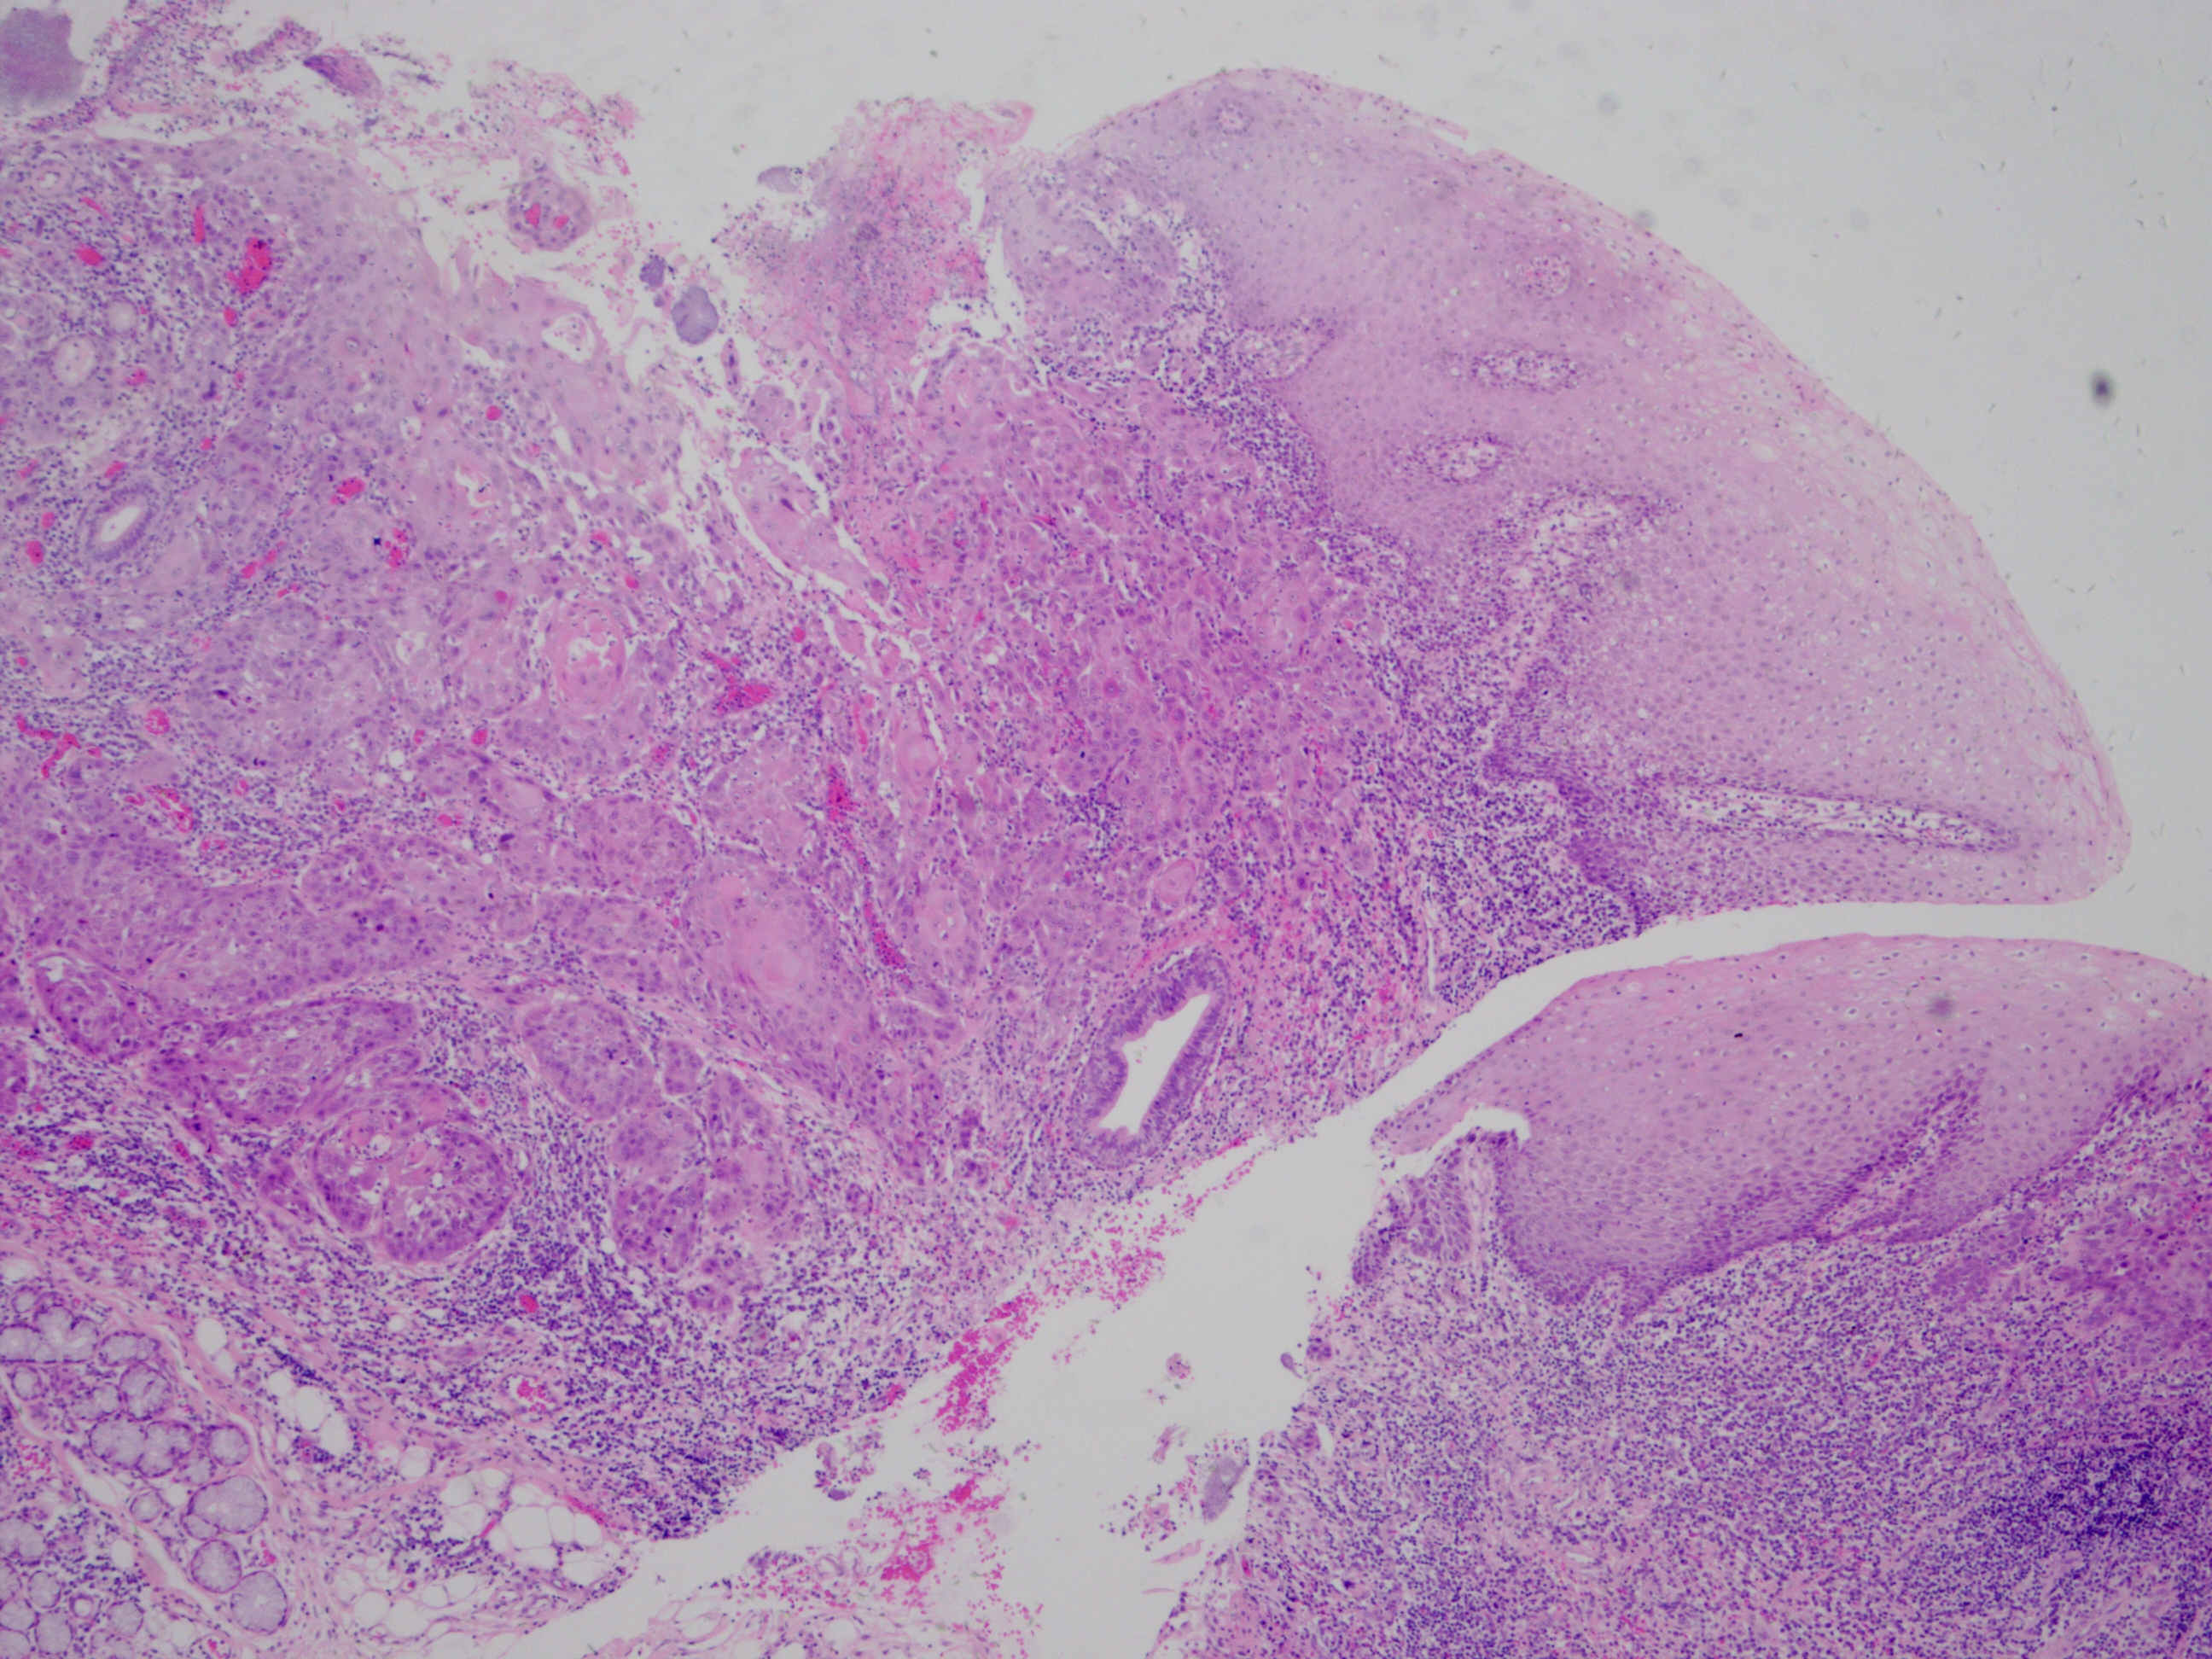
Image 1: H&E stain, 4x objective.
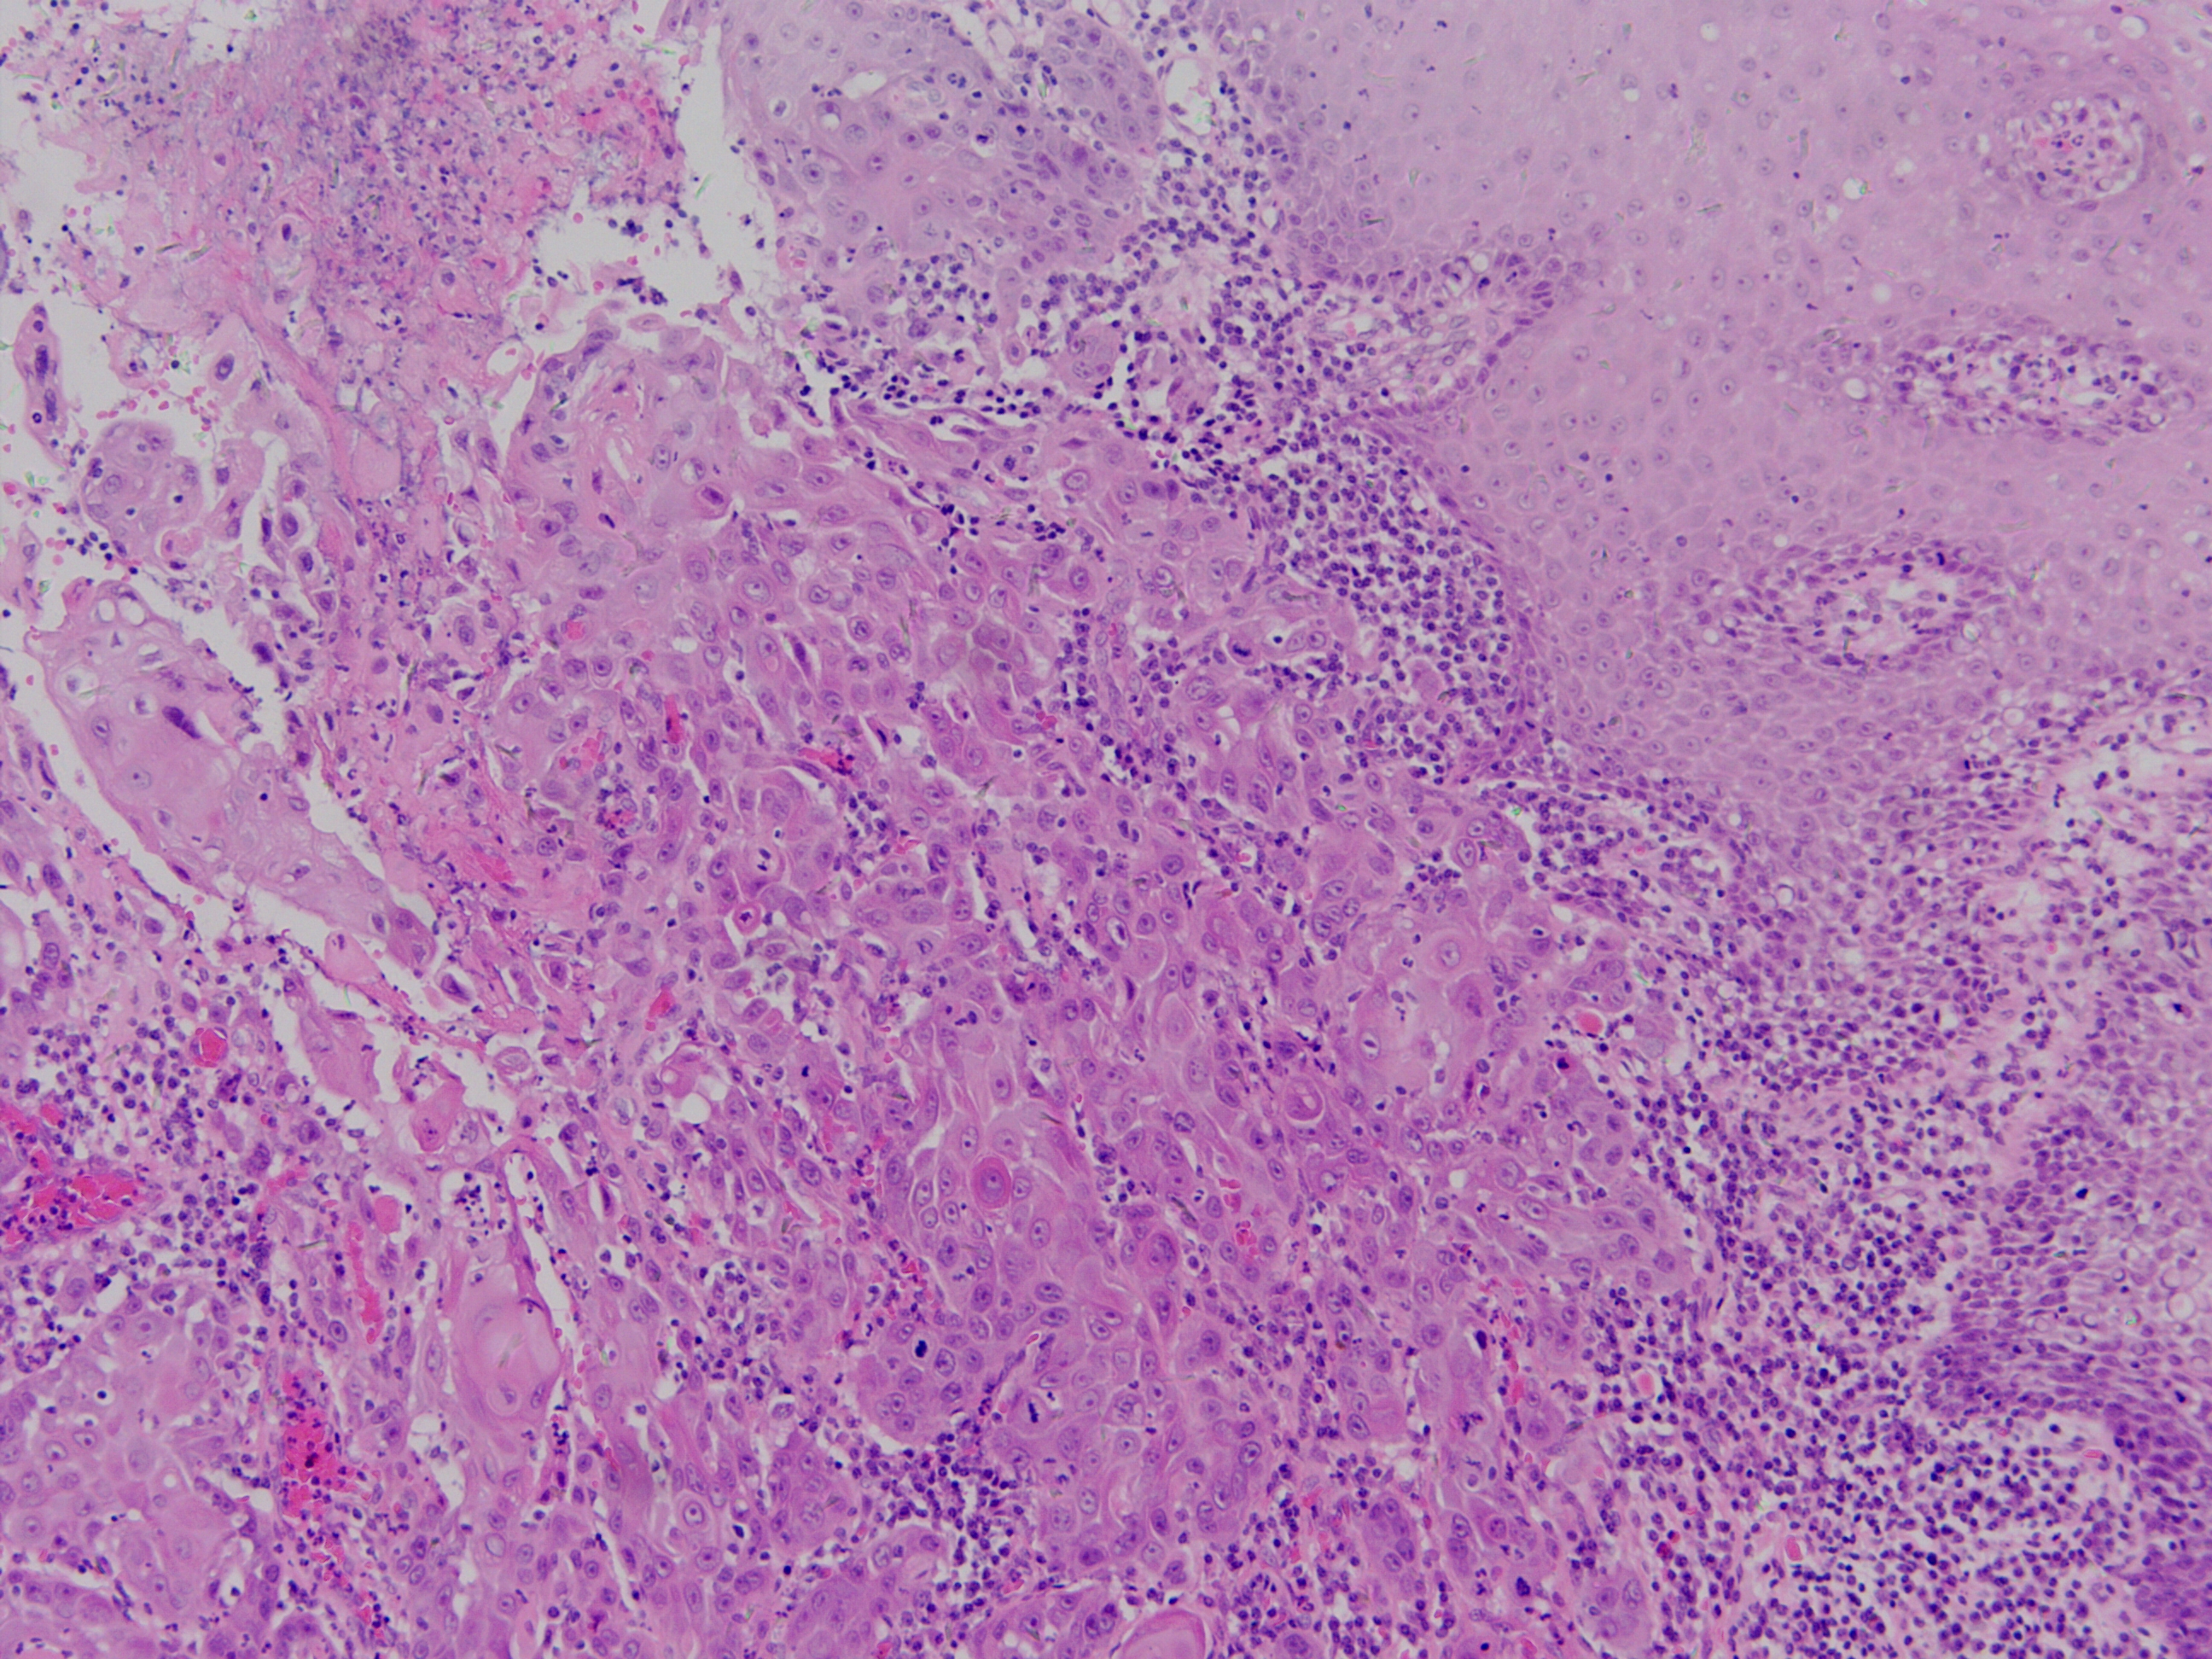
Image 2: H&E stain, 10x objective.
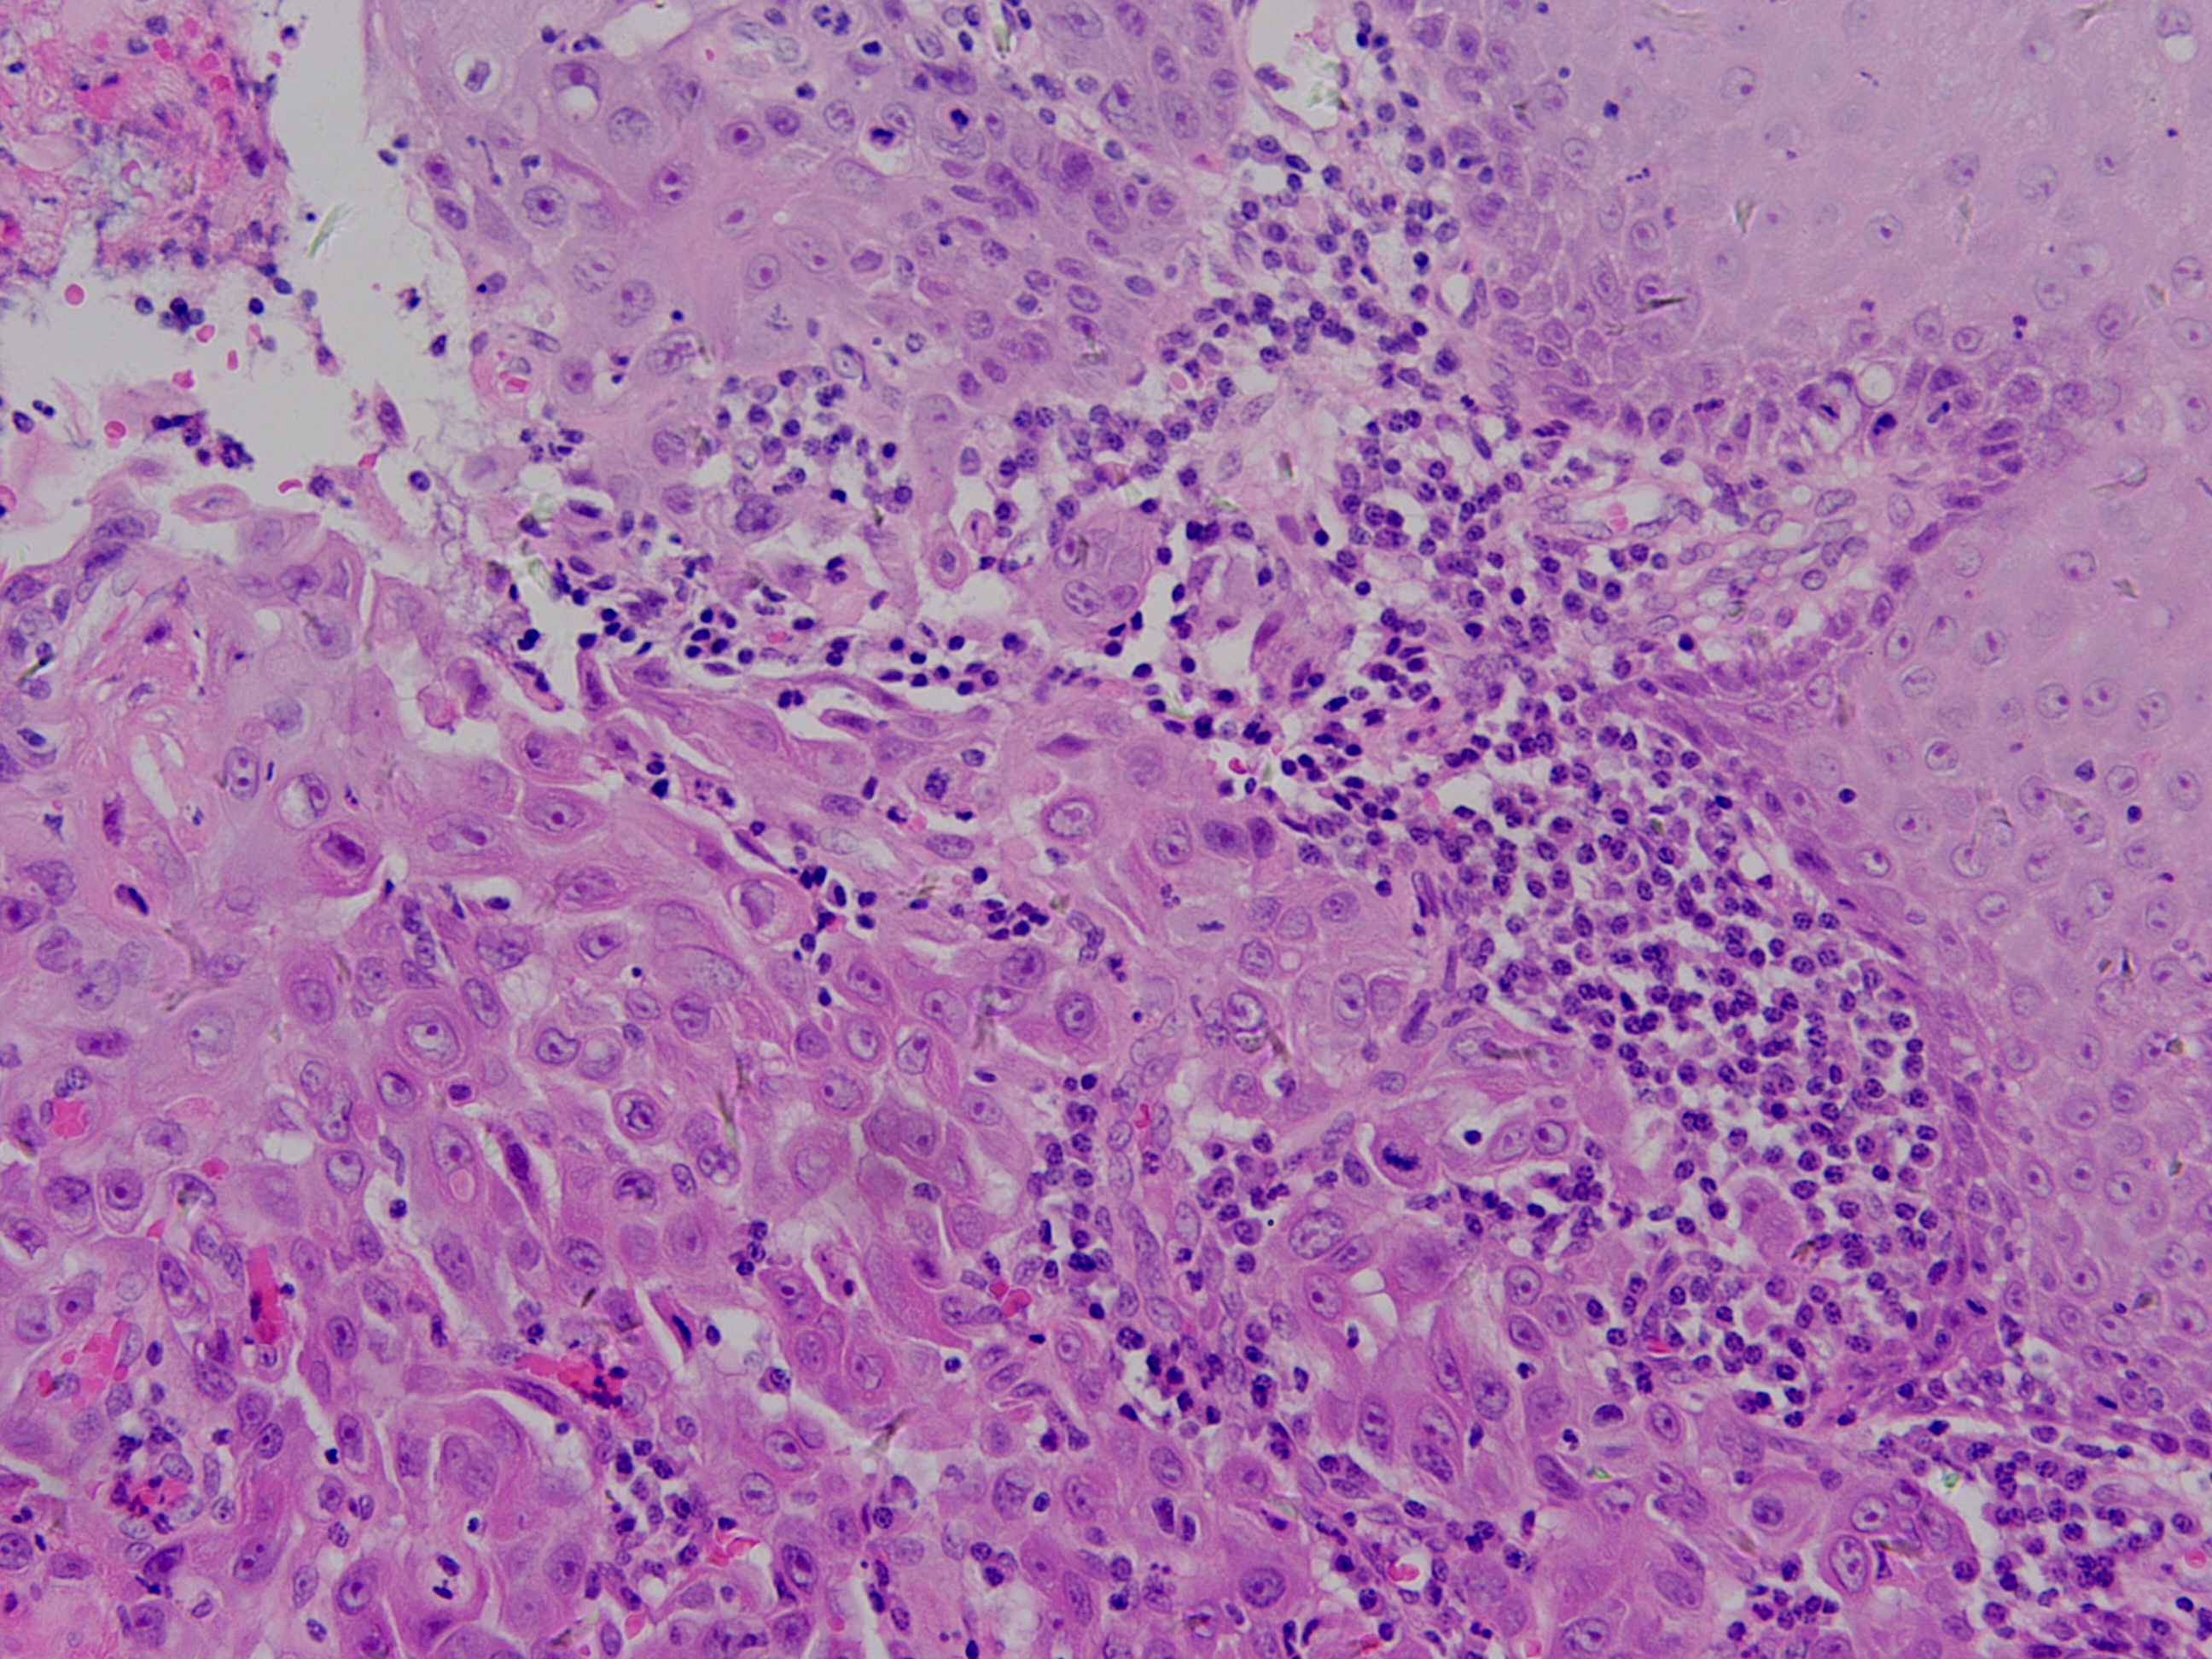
Image 3: H&E stain, 20x objective.
Paraffin section from the oropharynx or palate, H&E: three microscope photos from the tumor.
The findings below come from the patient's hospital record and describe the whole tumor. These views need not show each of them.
Diagnosis: squamous cell carcinoma
Histologic grade: well differentiated
Perineural invasion (PNI): not noted
Vascular invasion: not noted
Metastasis to head and neck lymph nodes: not noted
Surgical margin: clear of tumor